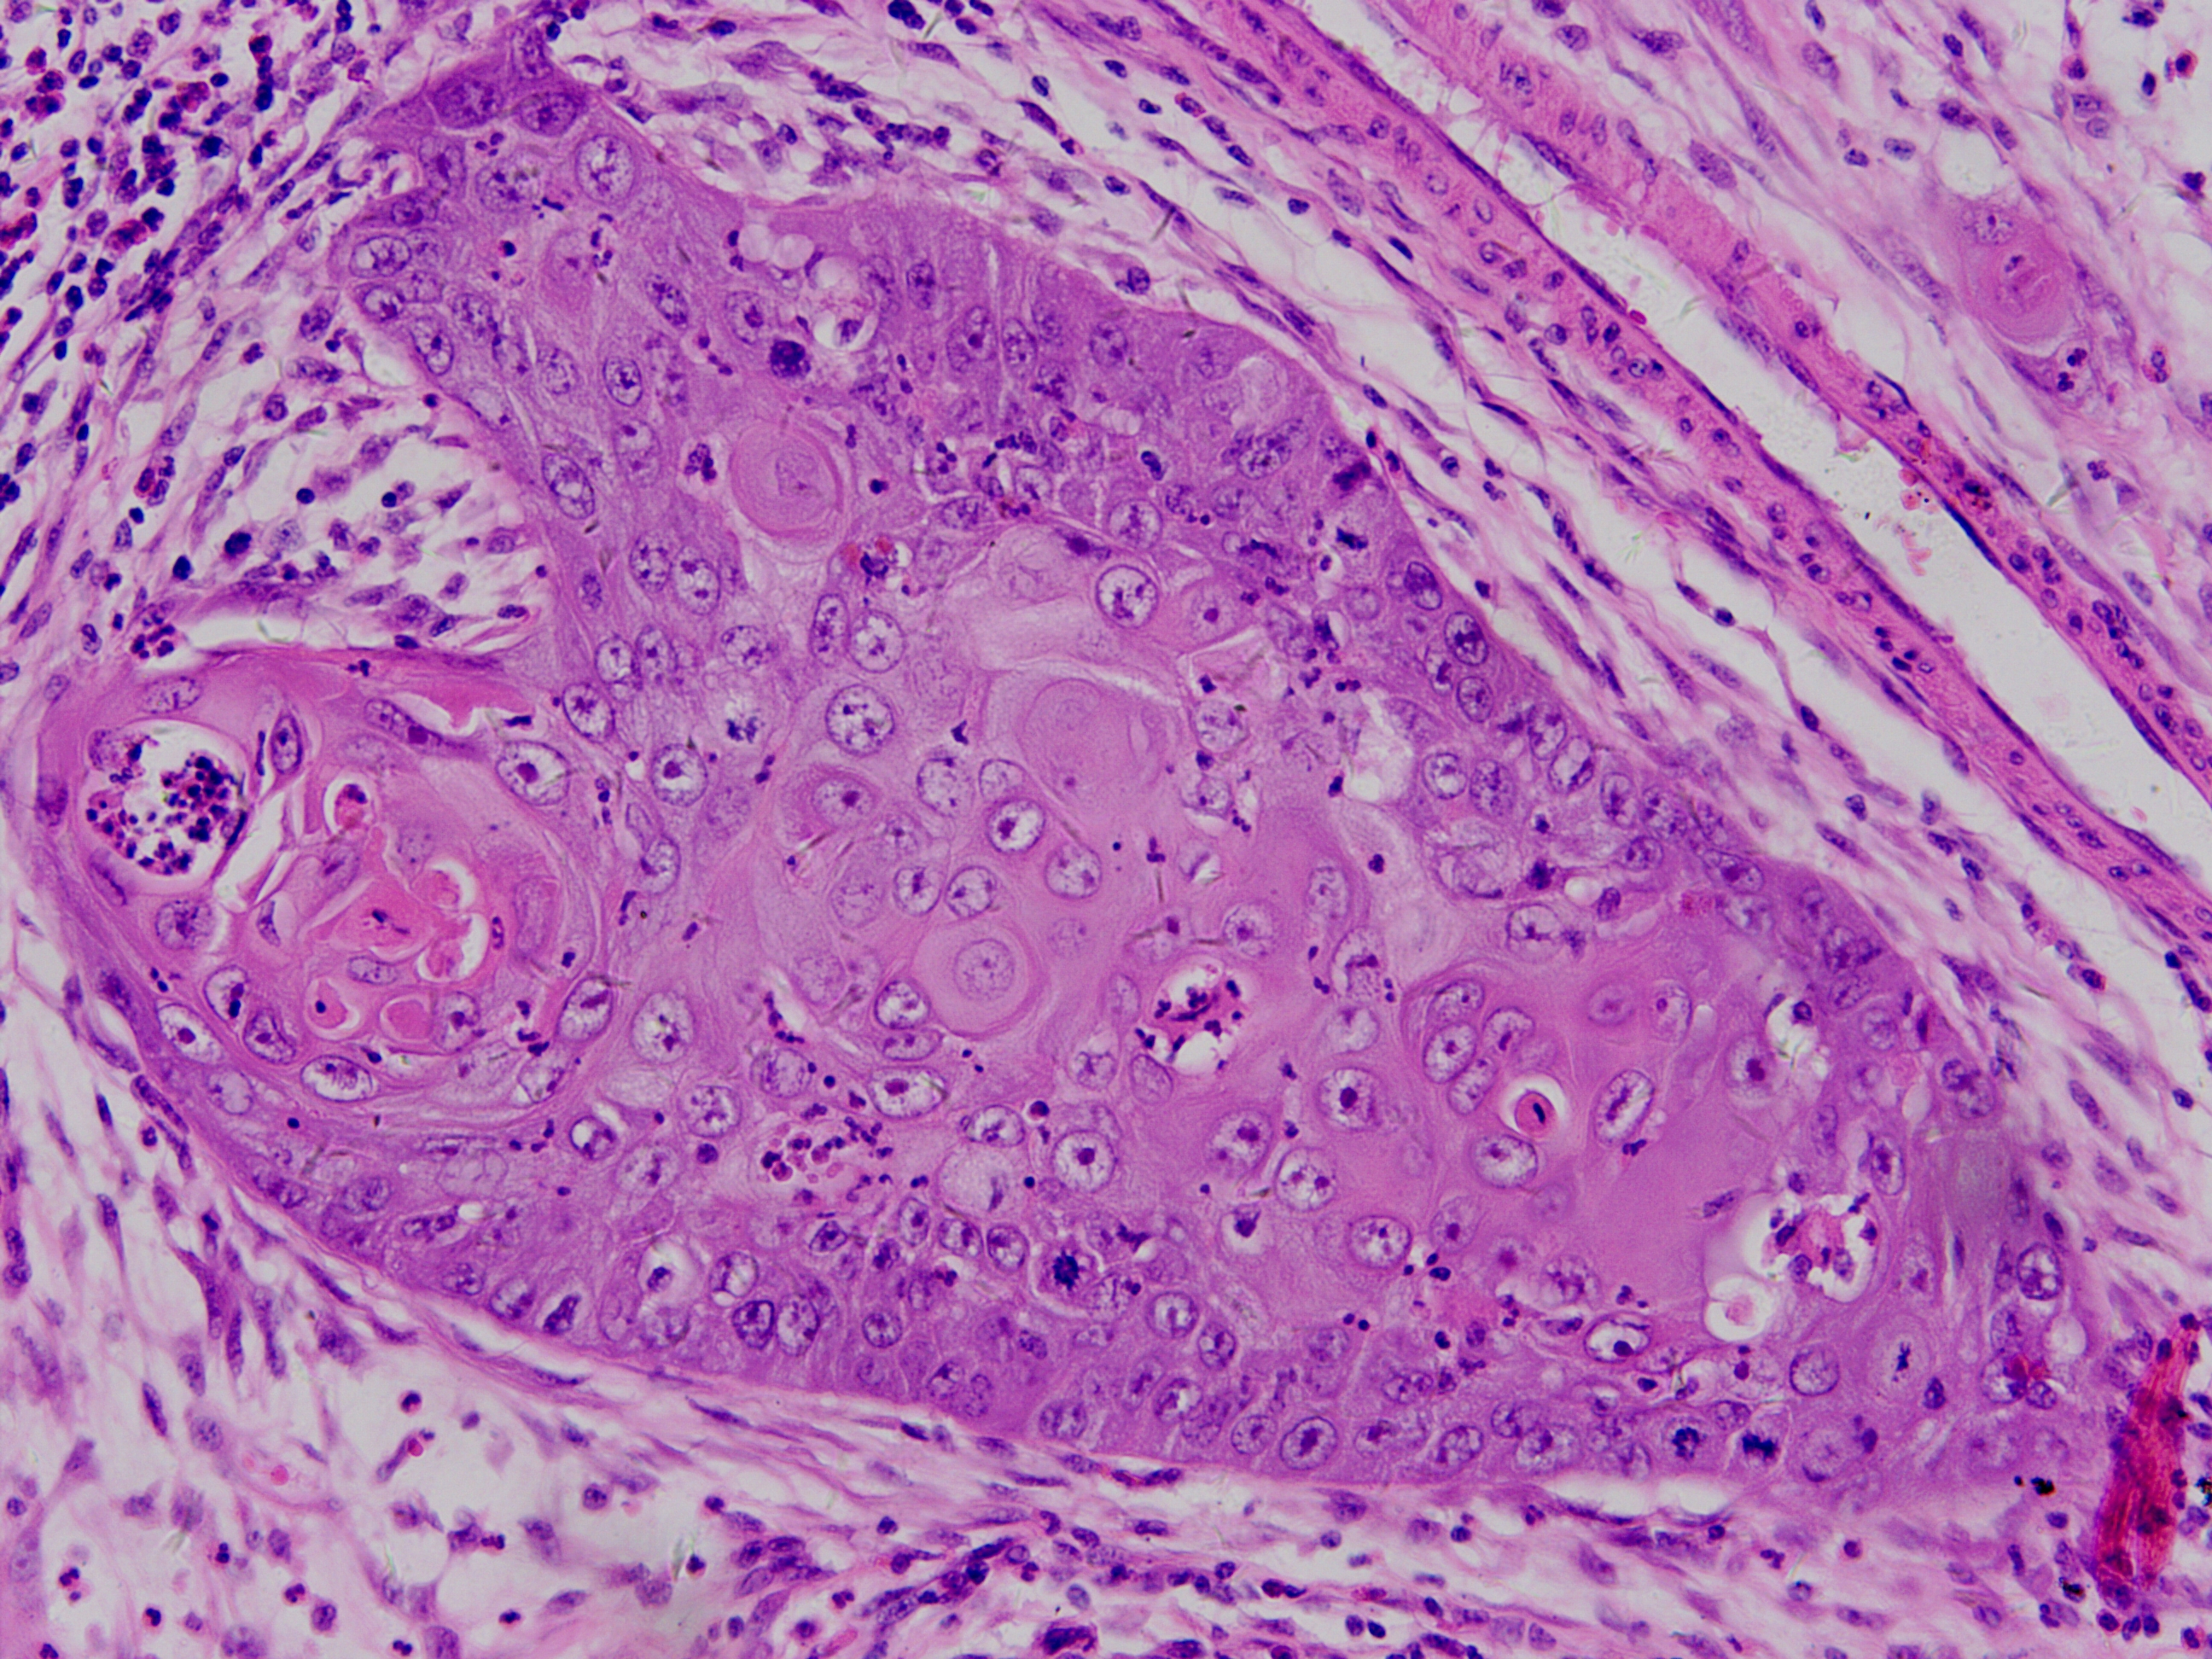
Above: 20× objective.
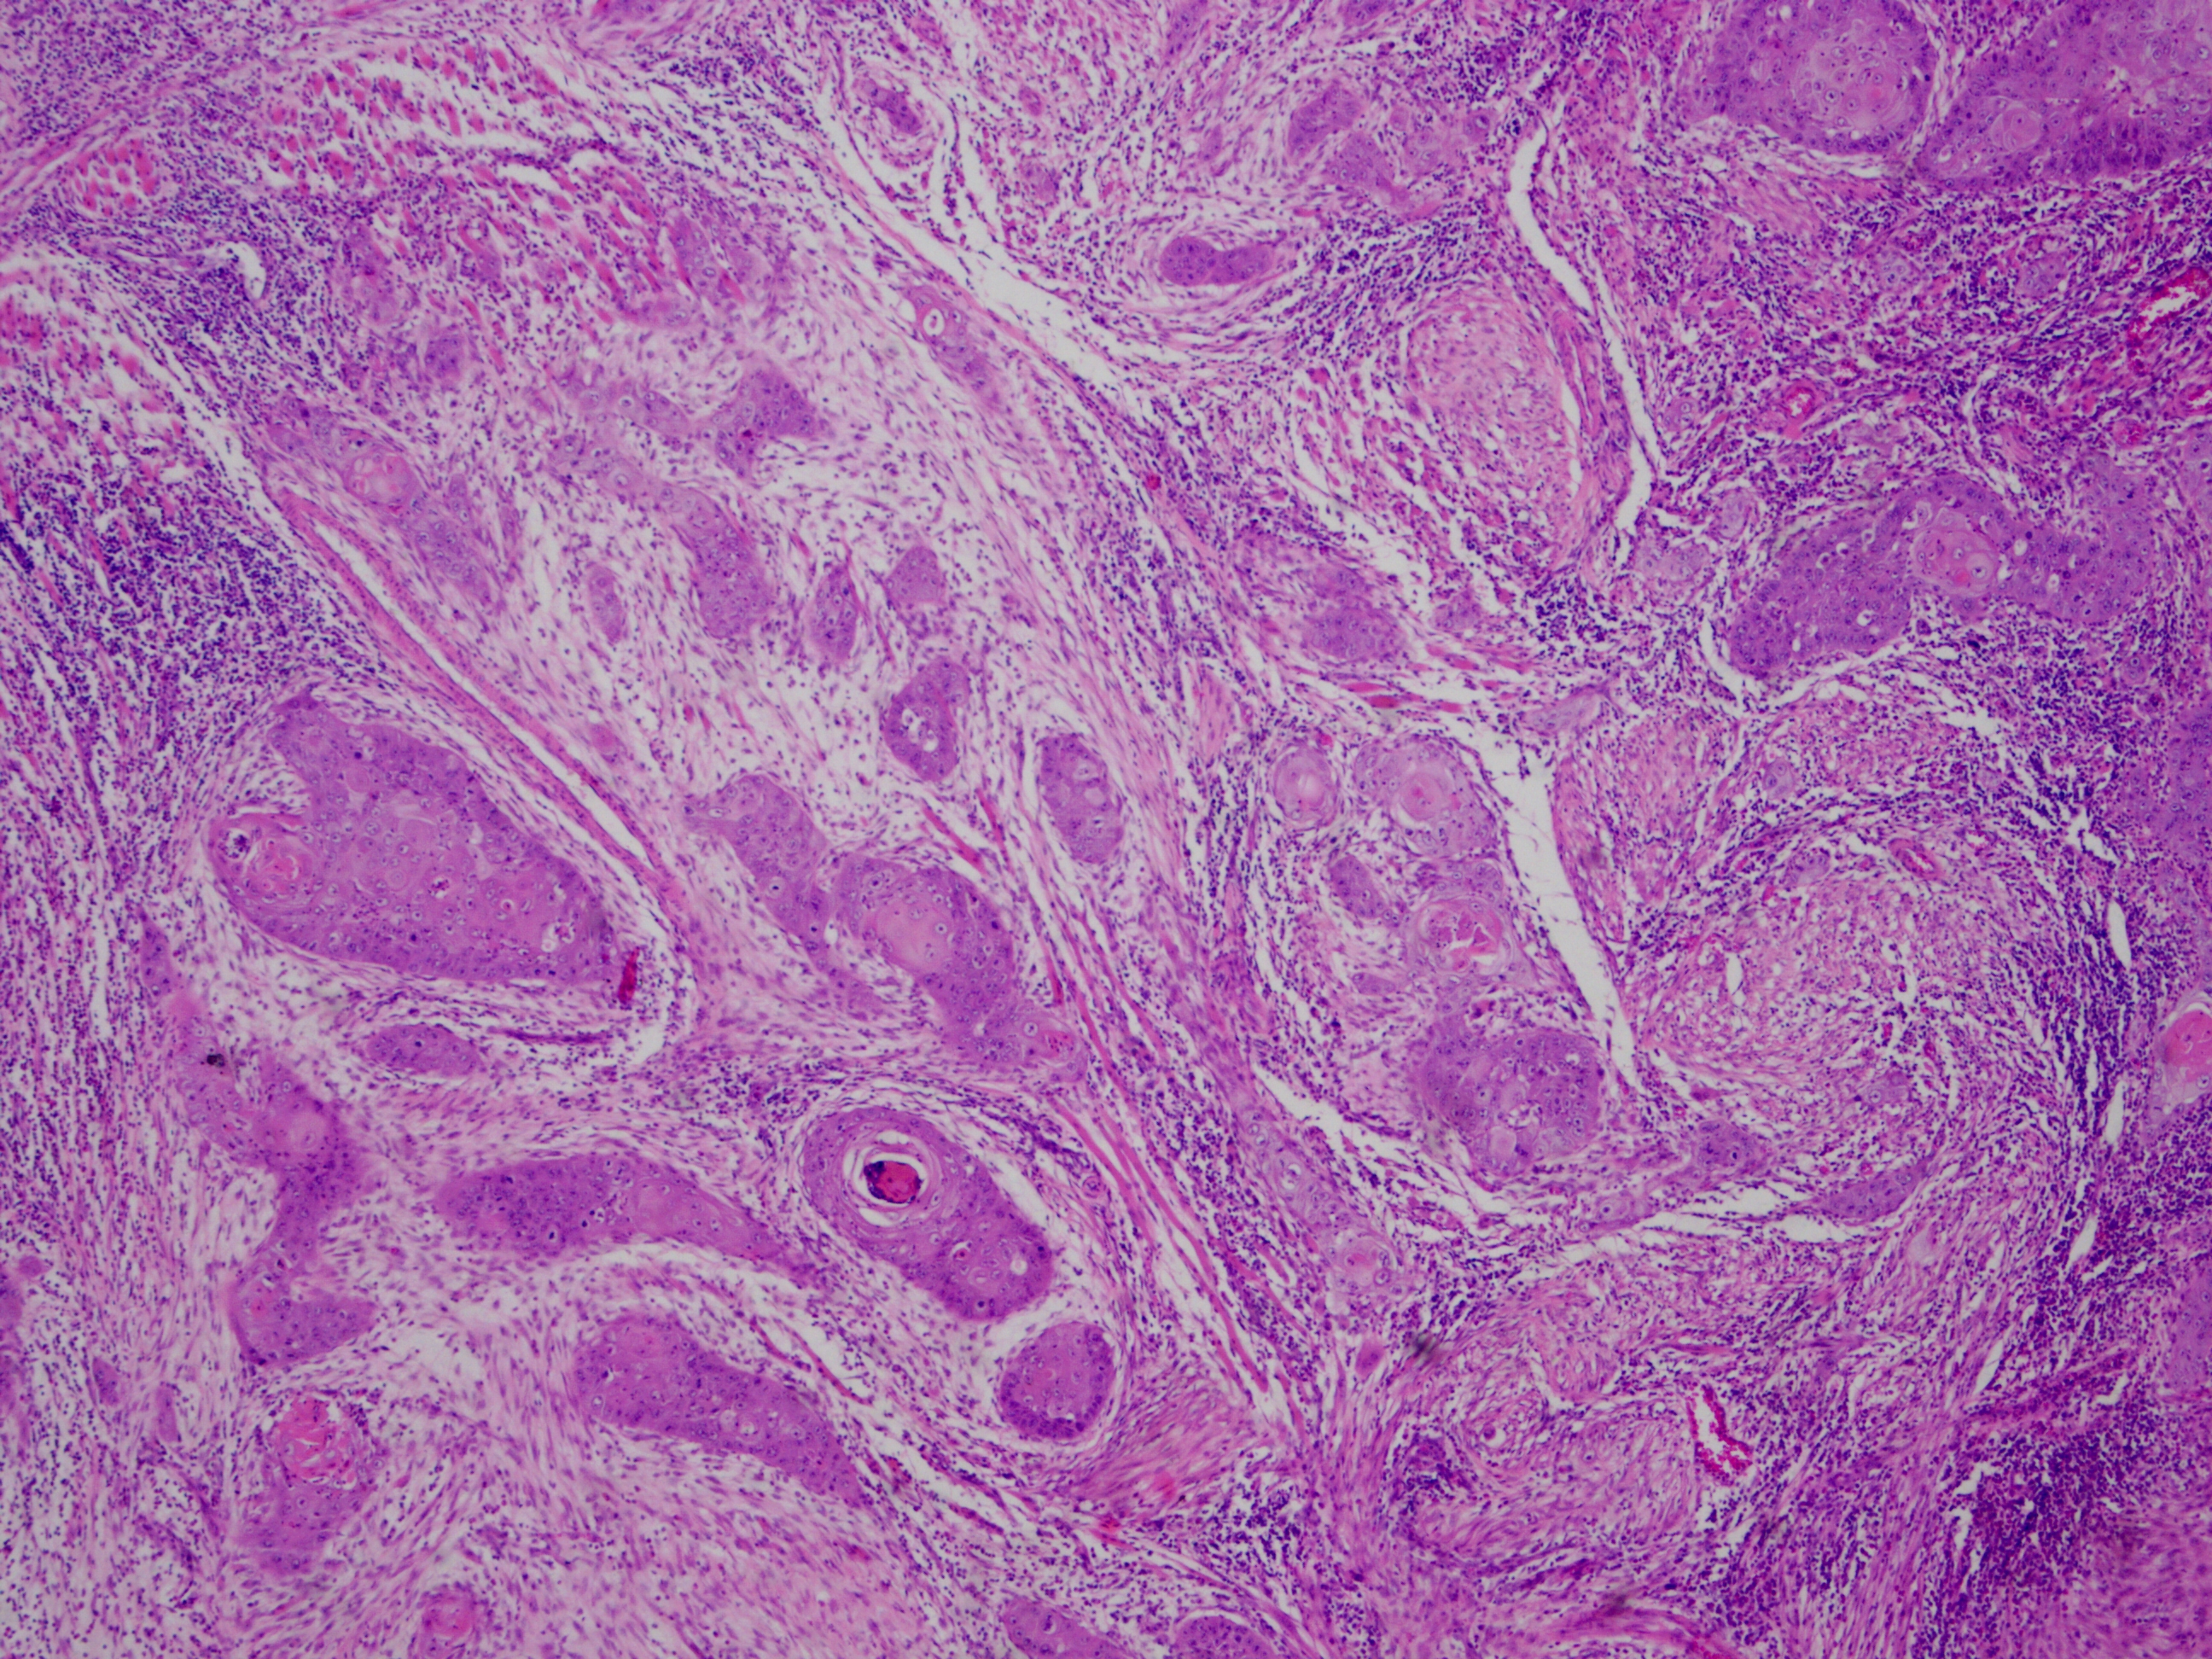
Above: 4× objective.
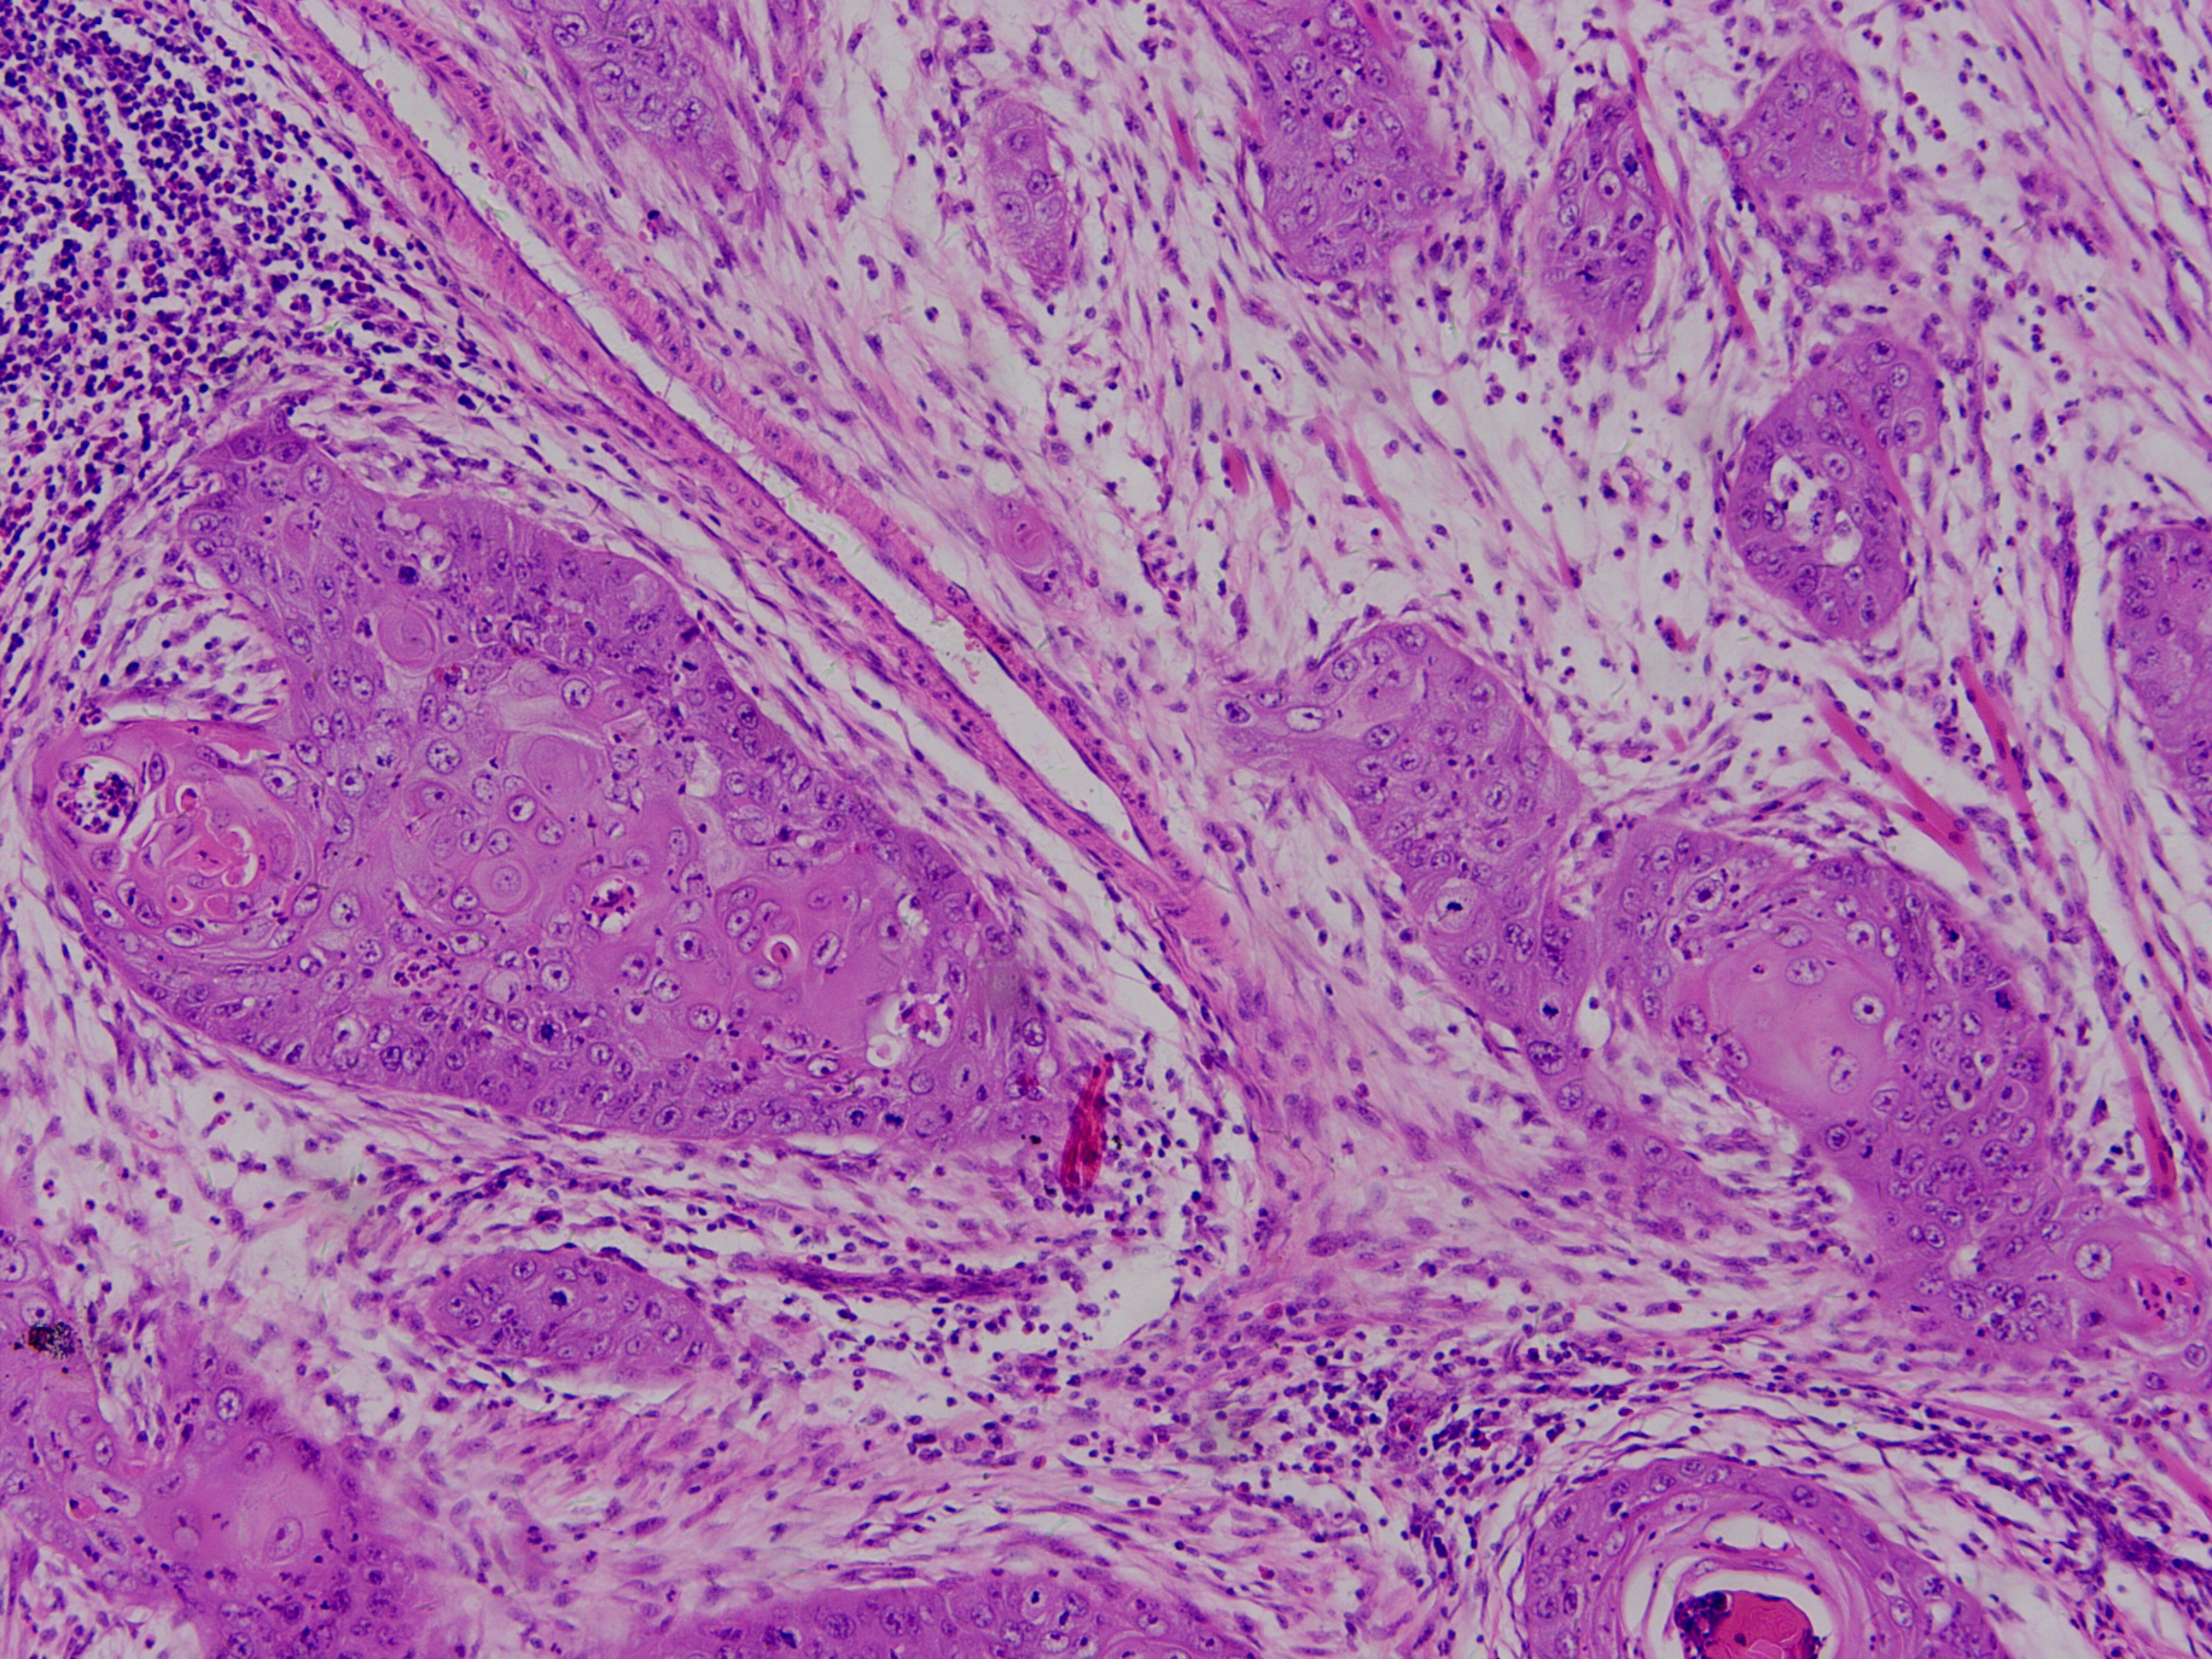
Above: 10× objective.
Hematoxylin and eosin section from the tongue, with the center of the lesion photographed through the microscope.
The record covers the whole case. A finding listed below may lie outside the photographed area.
{
  "diagnosis": "squamous cell carcinoma",
  "differentiation": "moderately differentiated",
  "recorded_in_chart": {
    "perineural_invasion": false,
    "vascular_invasion": false,
    "lymph_node_metastasis": false,
    "surgical_margin": "negative"
  }
}